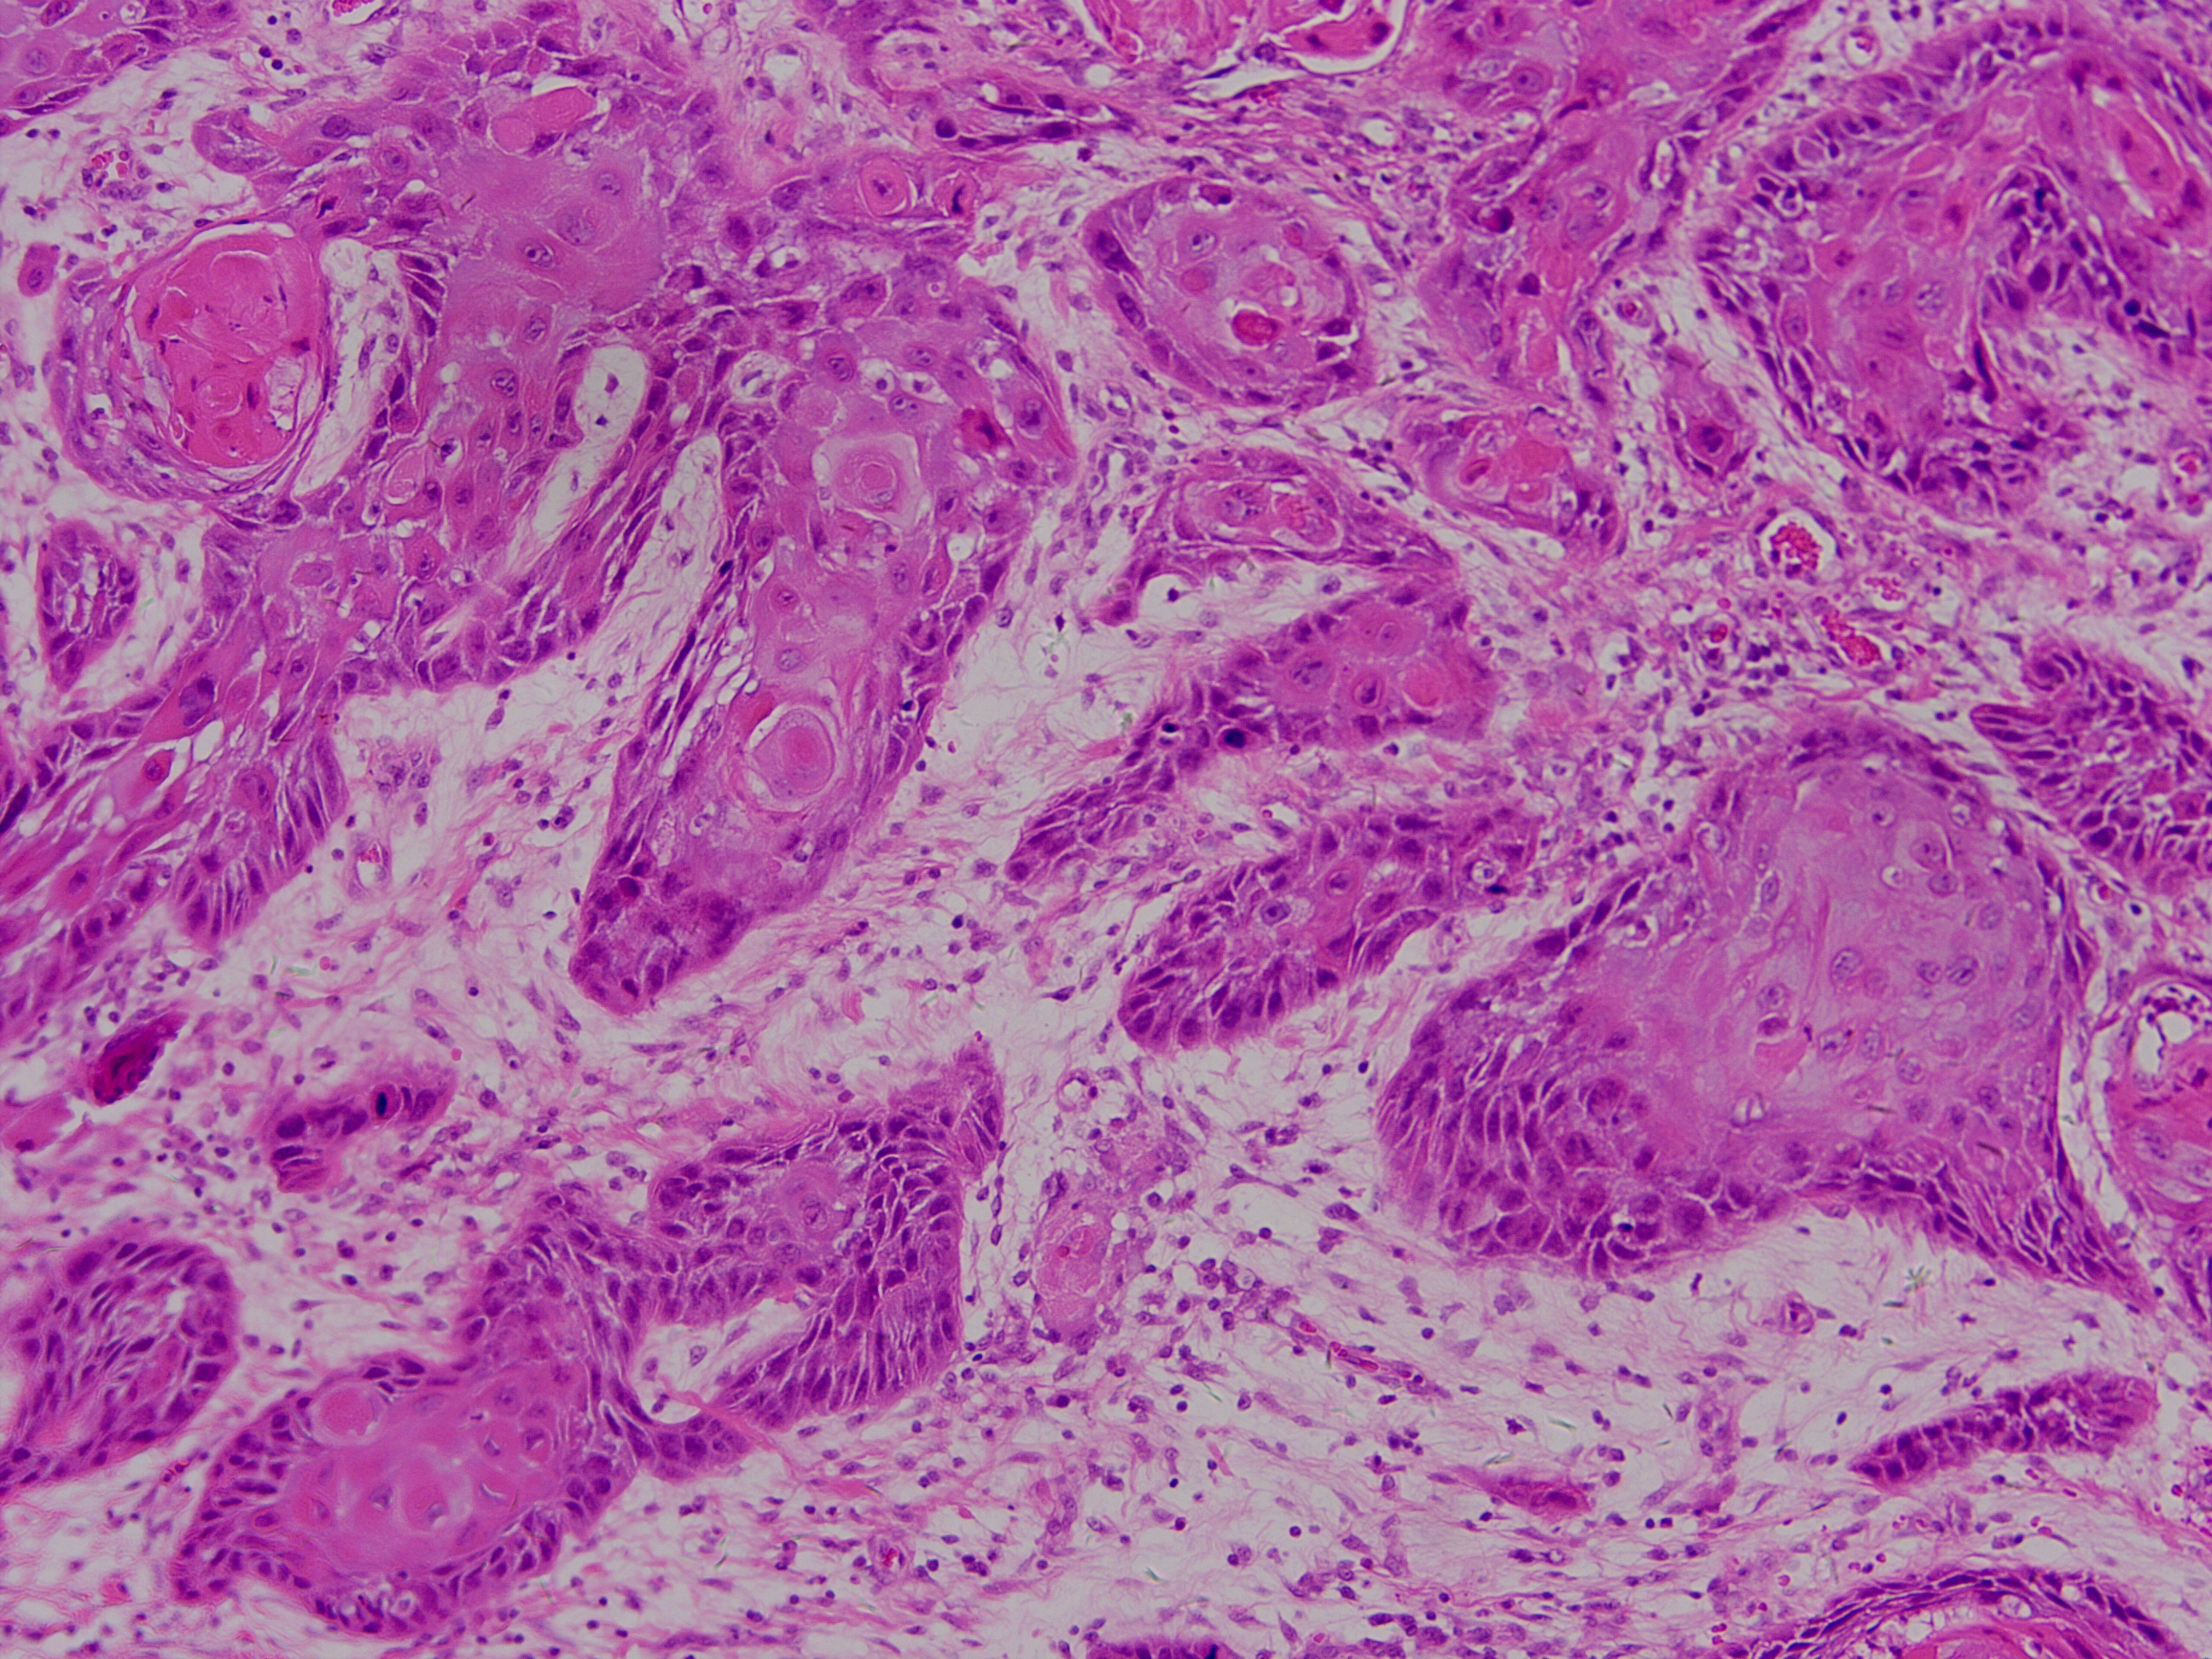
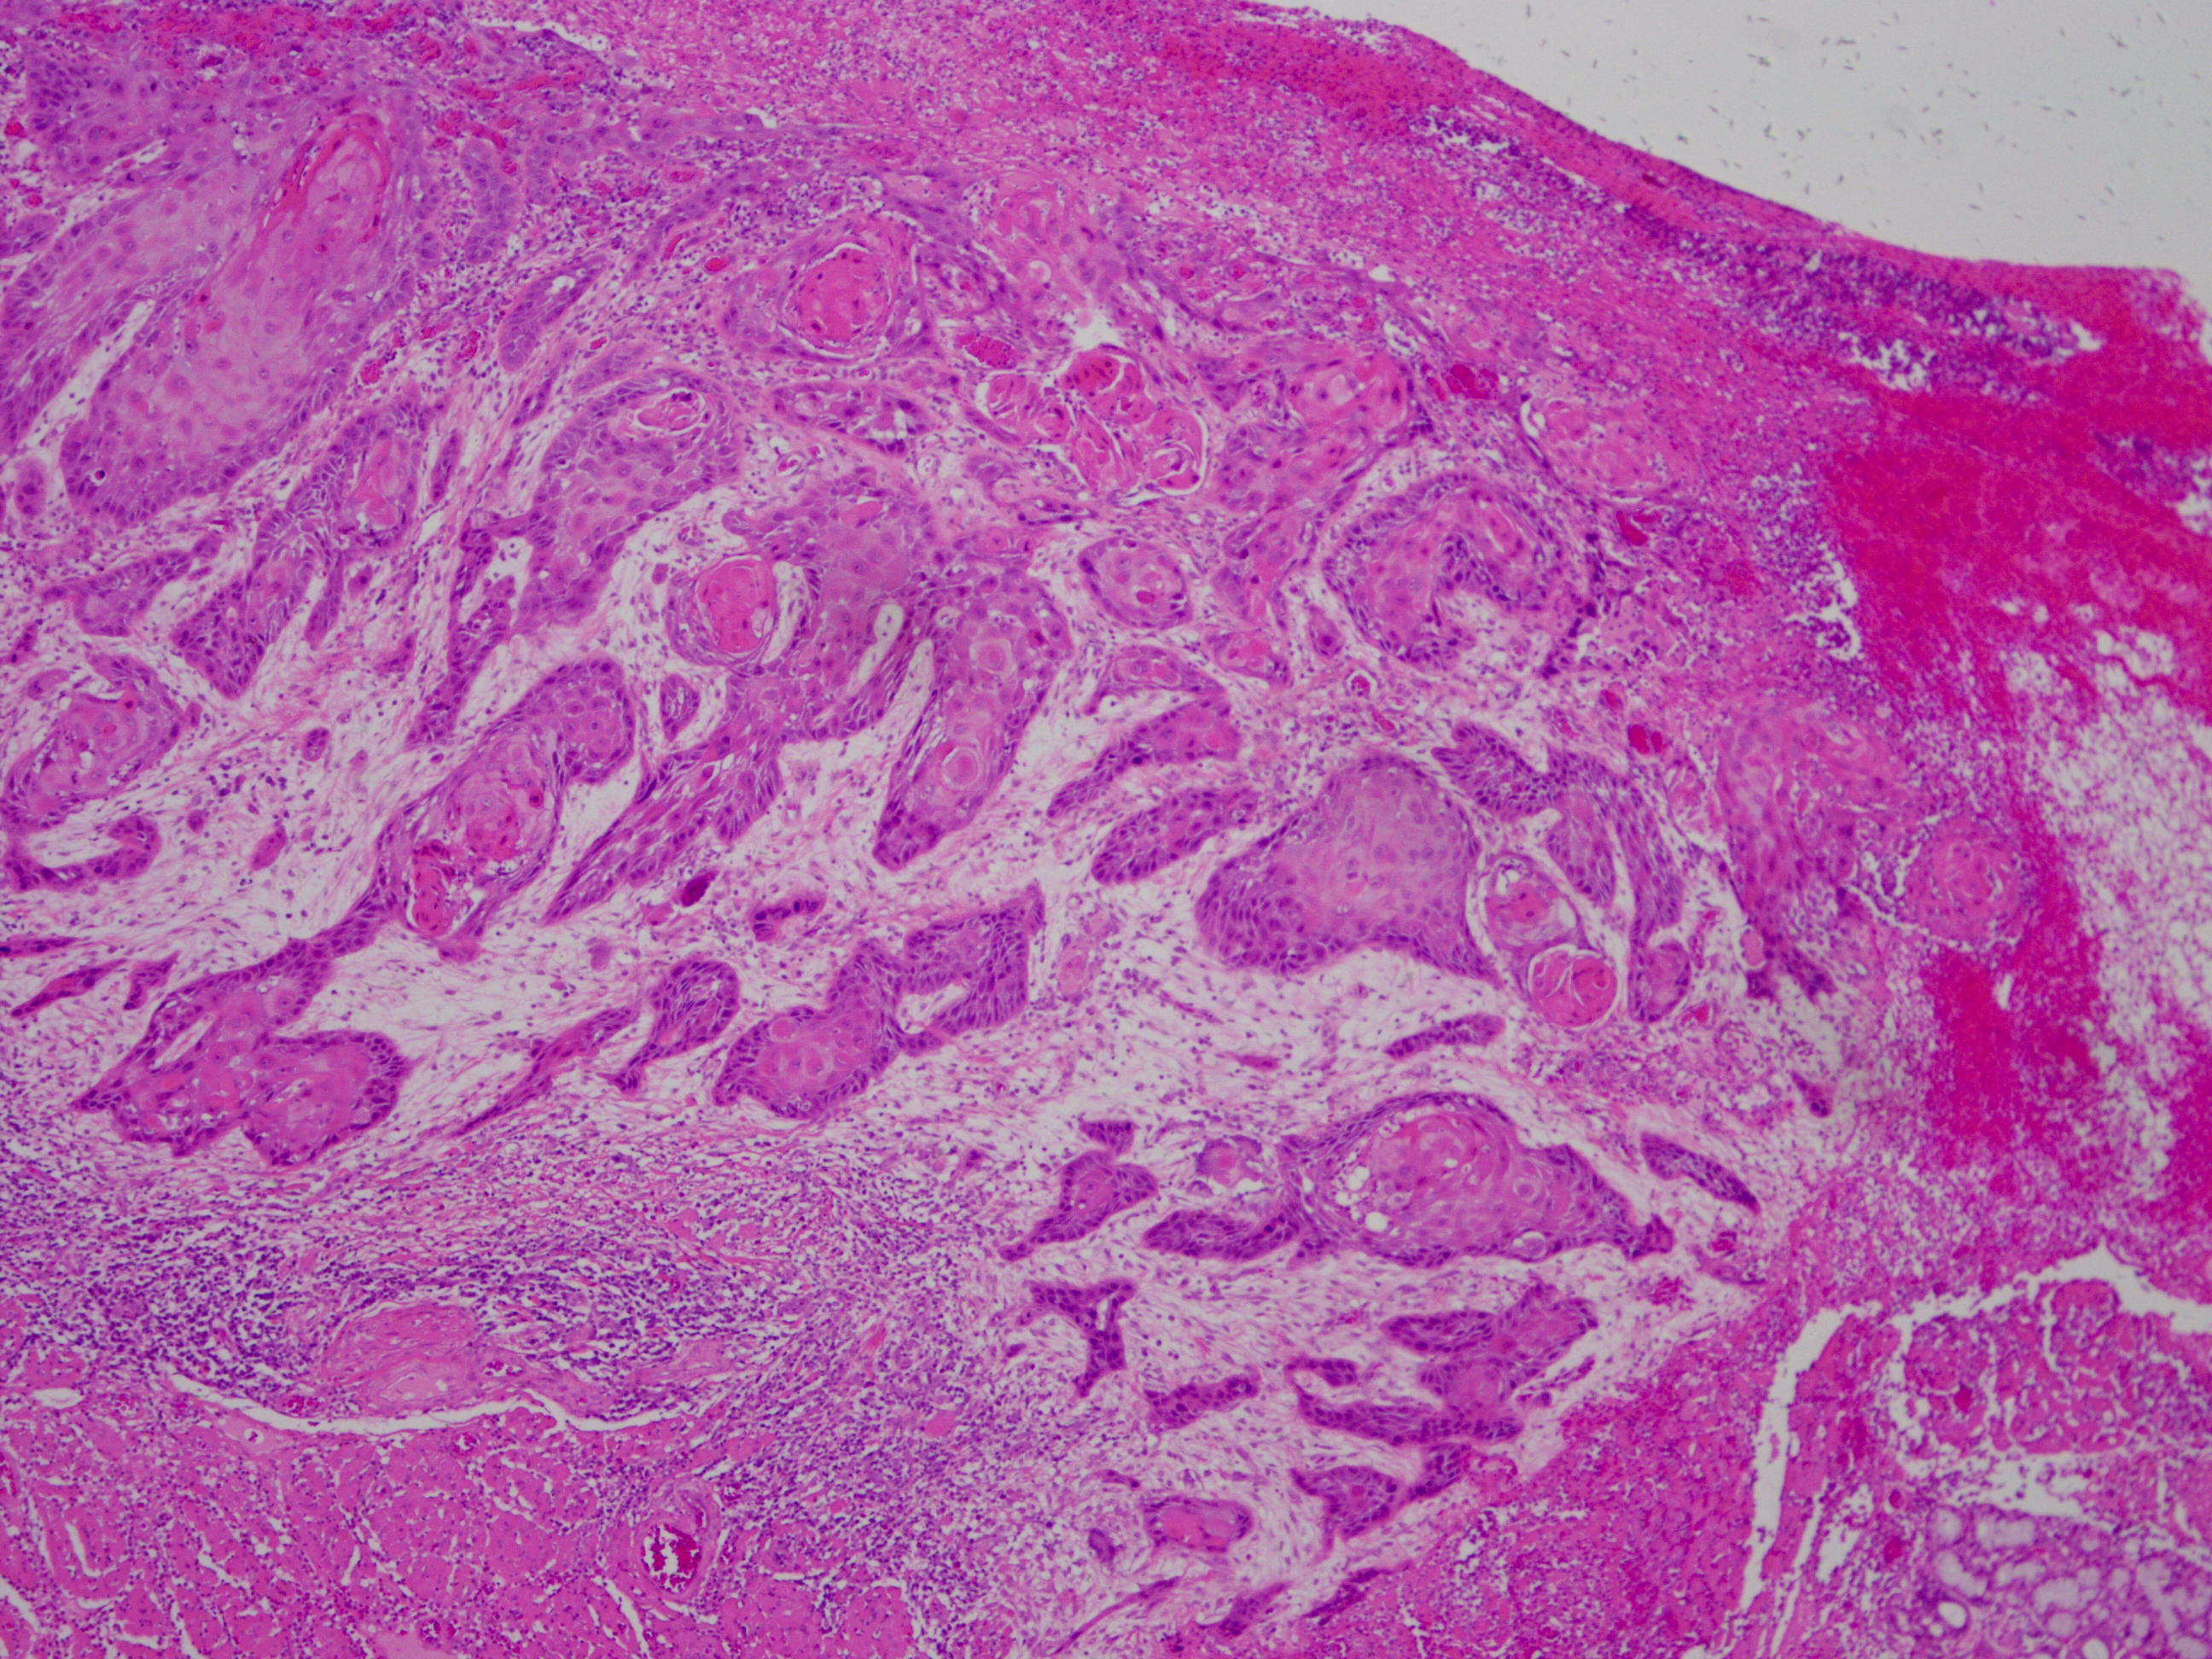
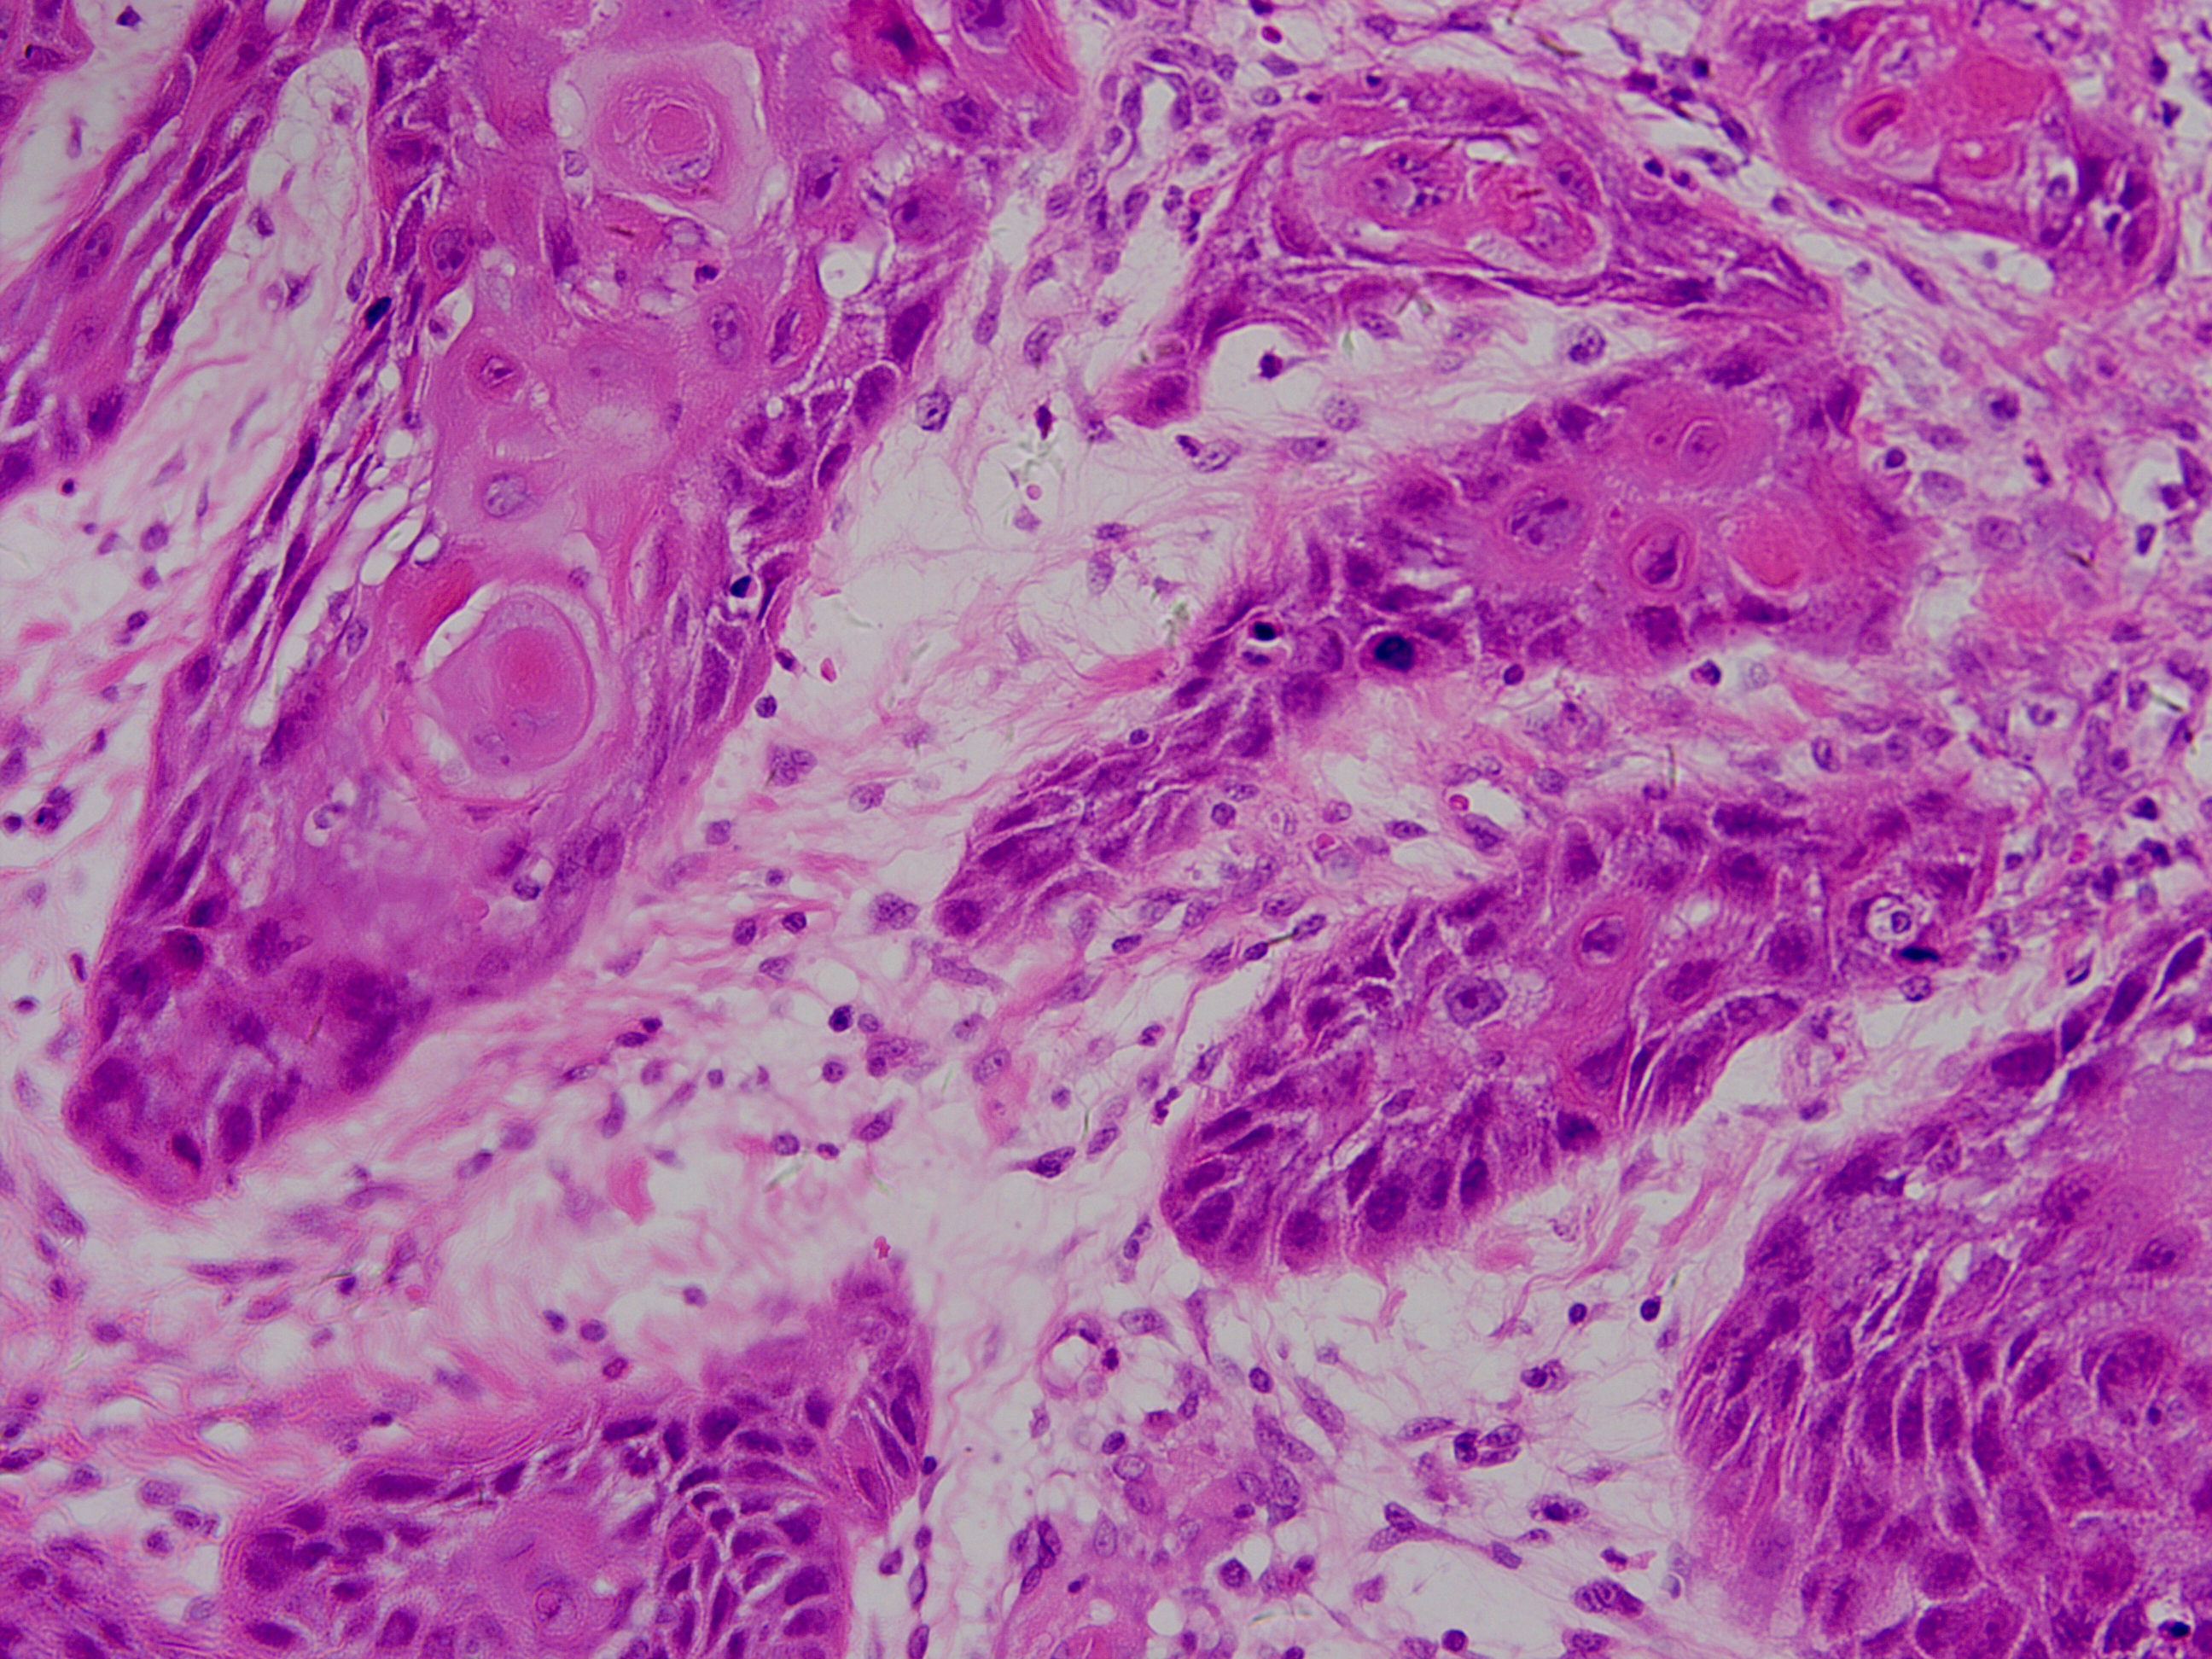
Three views of one area using 10x, 4x and 20x objectives, in that order: a lesion removed from the tongue, stained with H&E, showing the core of the tumor.
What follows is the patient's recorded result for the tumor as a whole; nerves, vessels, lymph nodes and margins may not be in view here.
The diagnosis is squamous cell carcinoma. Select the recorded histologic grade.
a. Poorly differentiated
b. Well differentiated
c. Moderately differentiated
Answer: c. Moderately differentiated.
No evidence of perineural invasion, intravascular tumor emboli or regional lymph node metastasis is recorded. The record gives the surgical margin as negative.